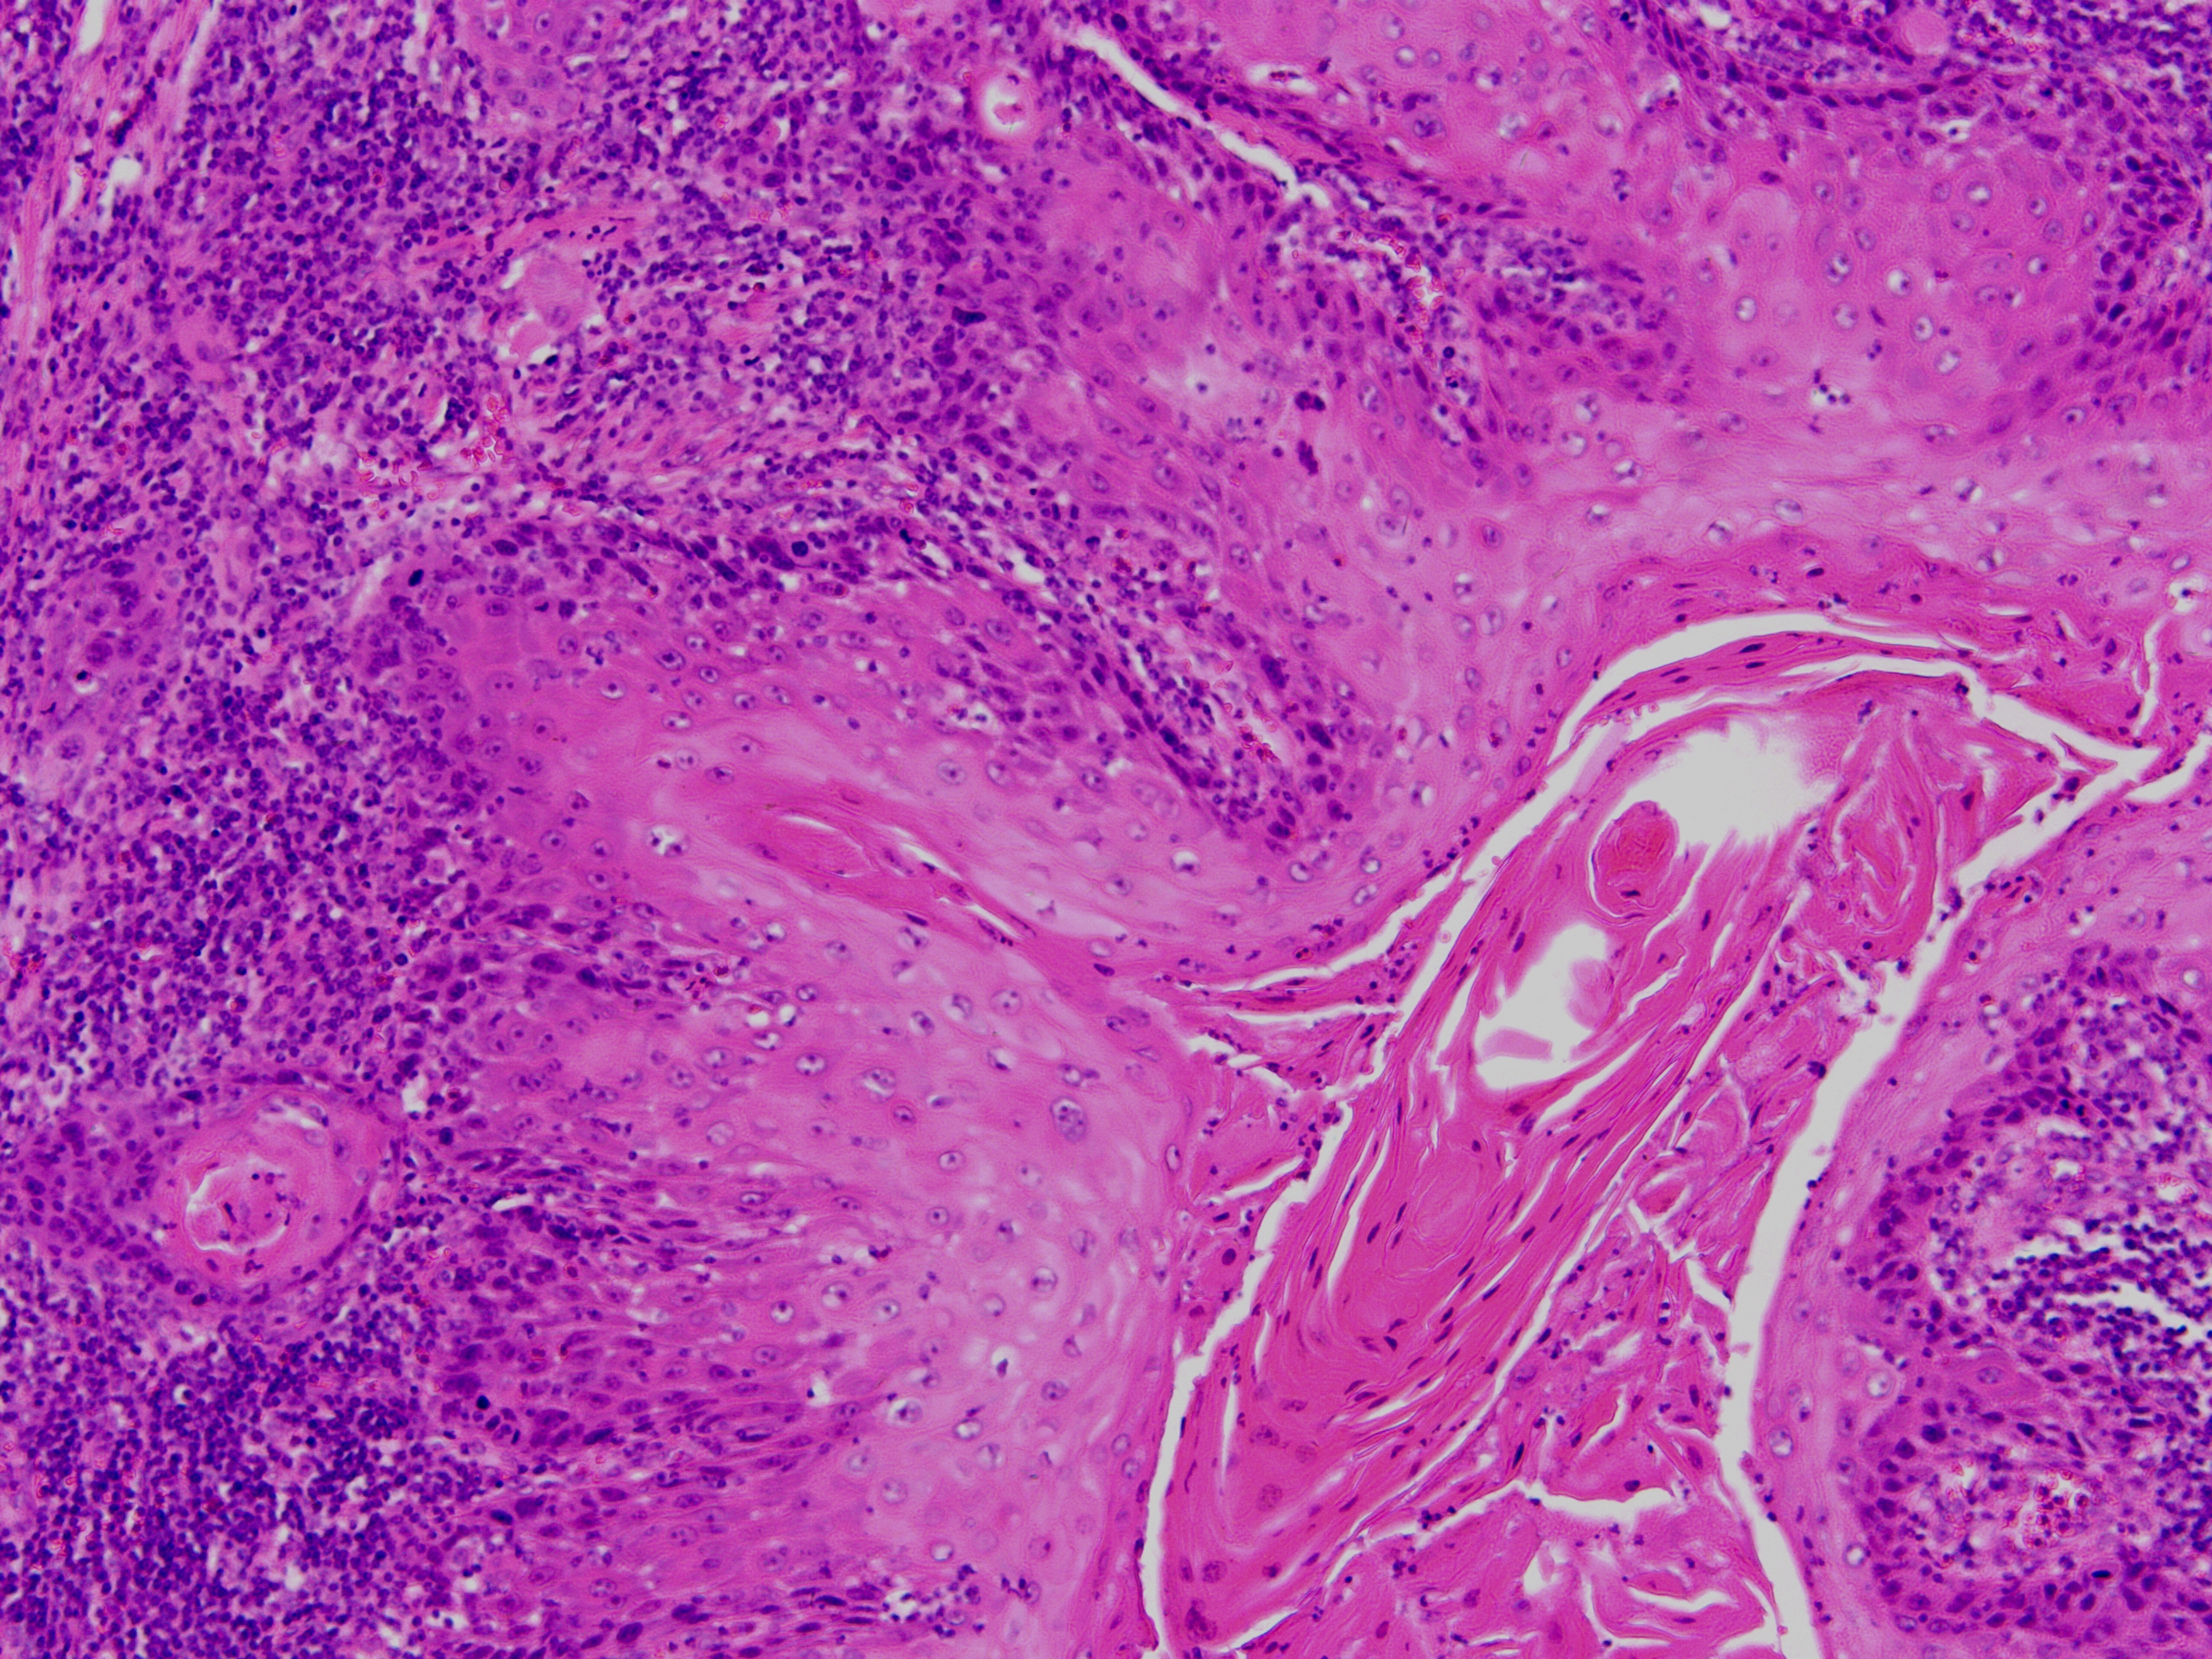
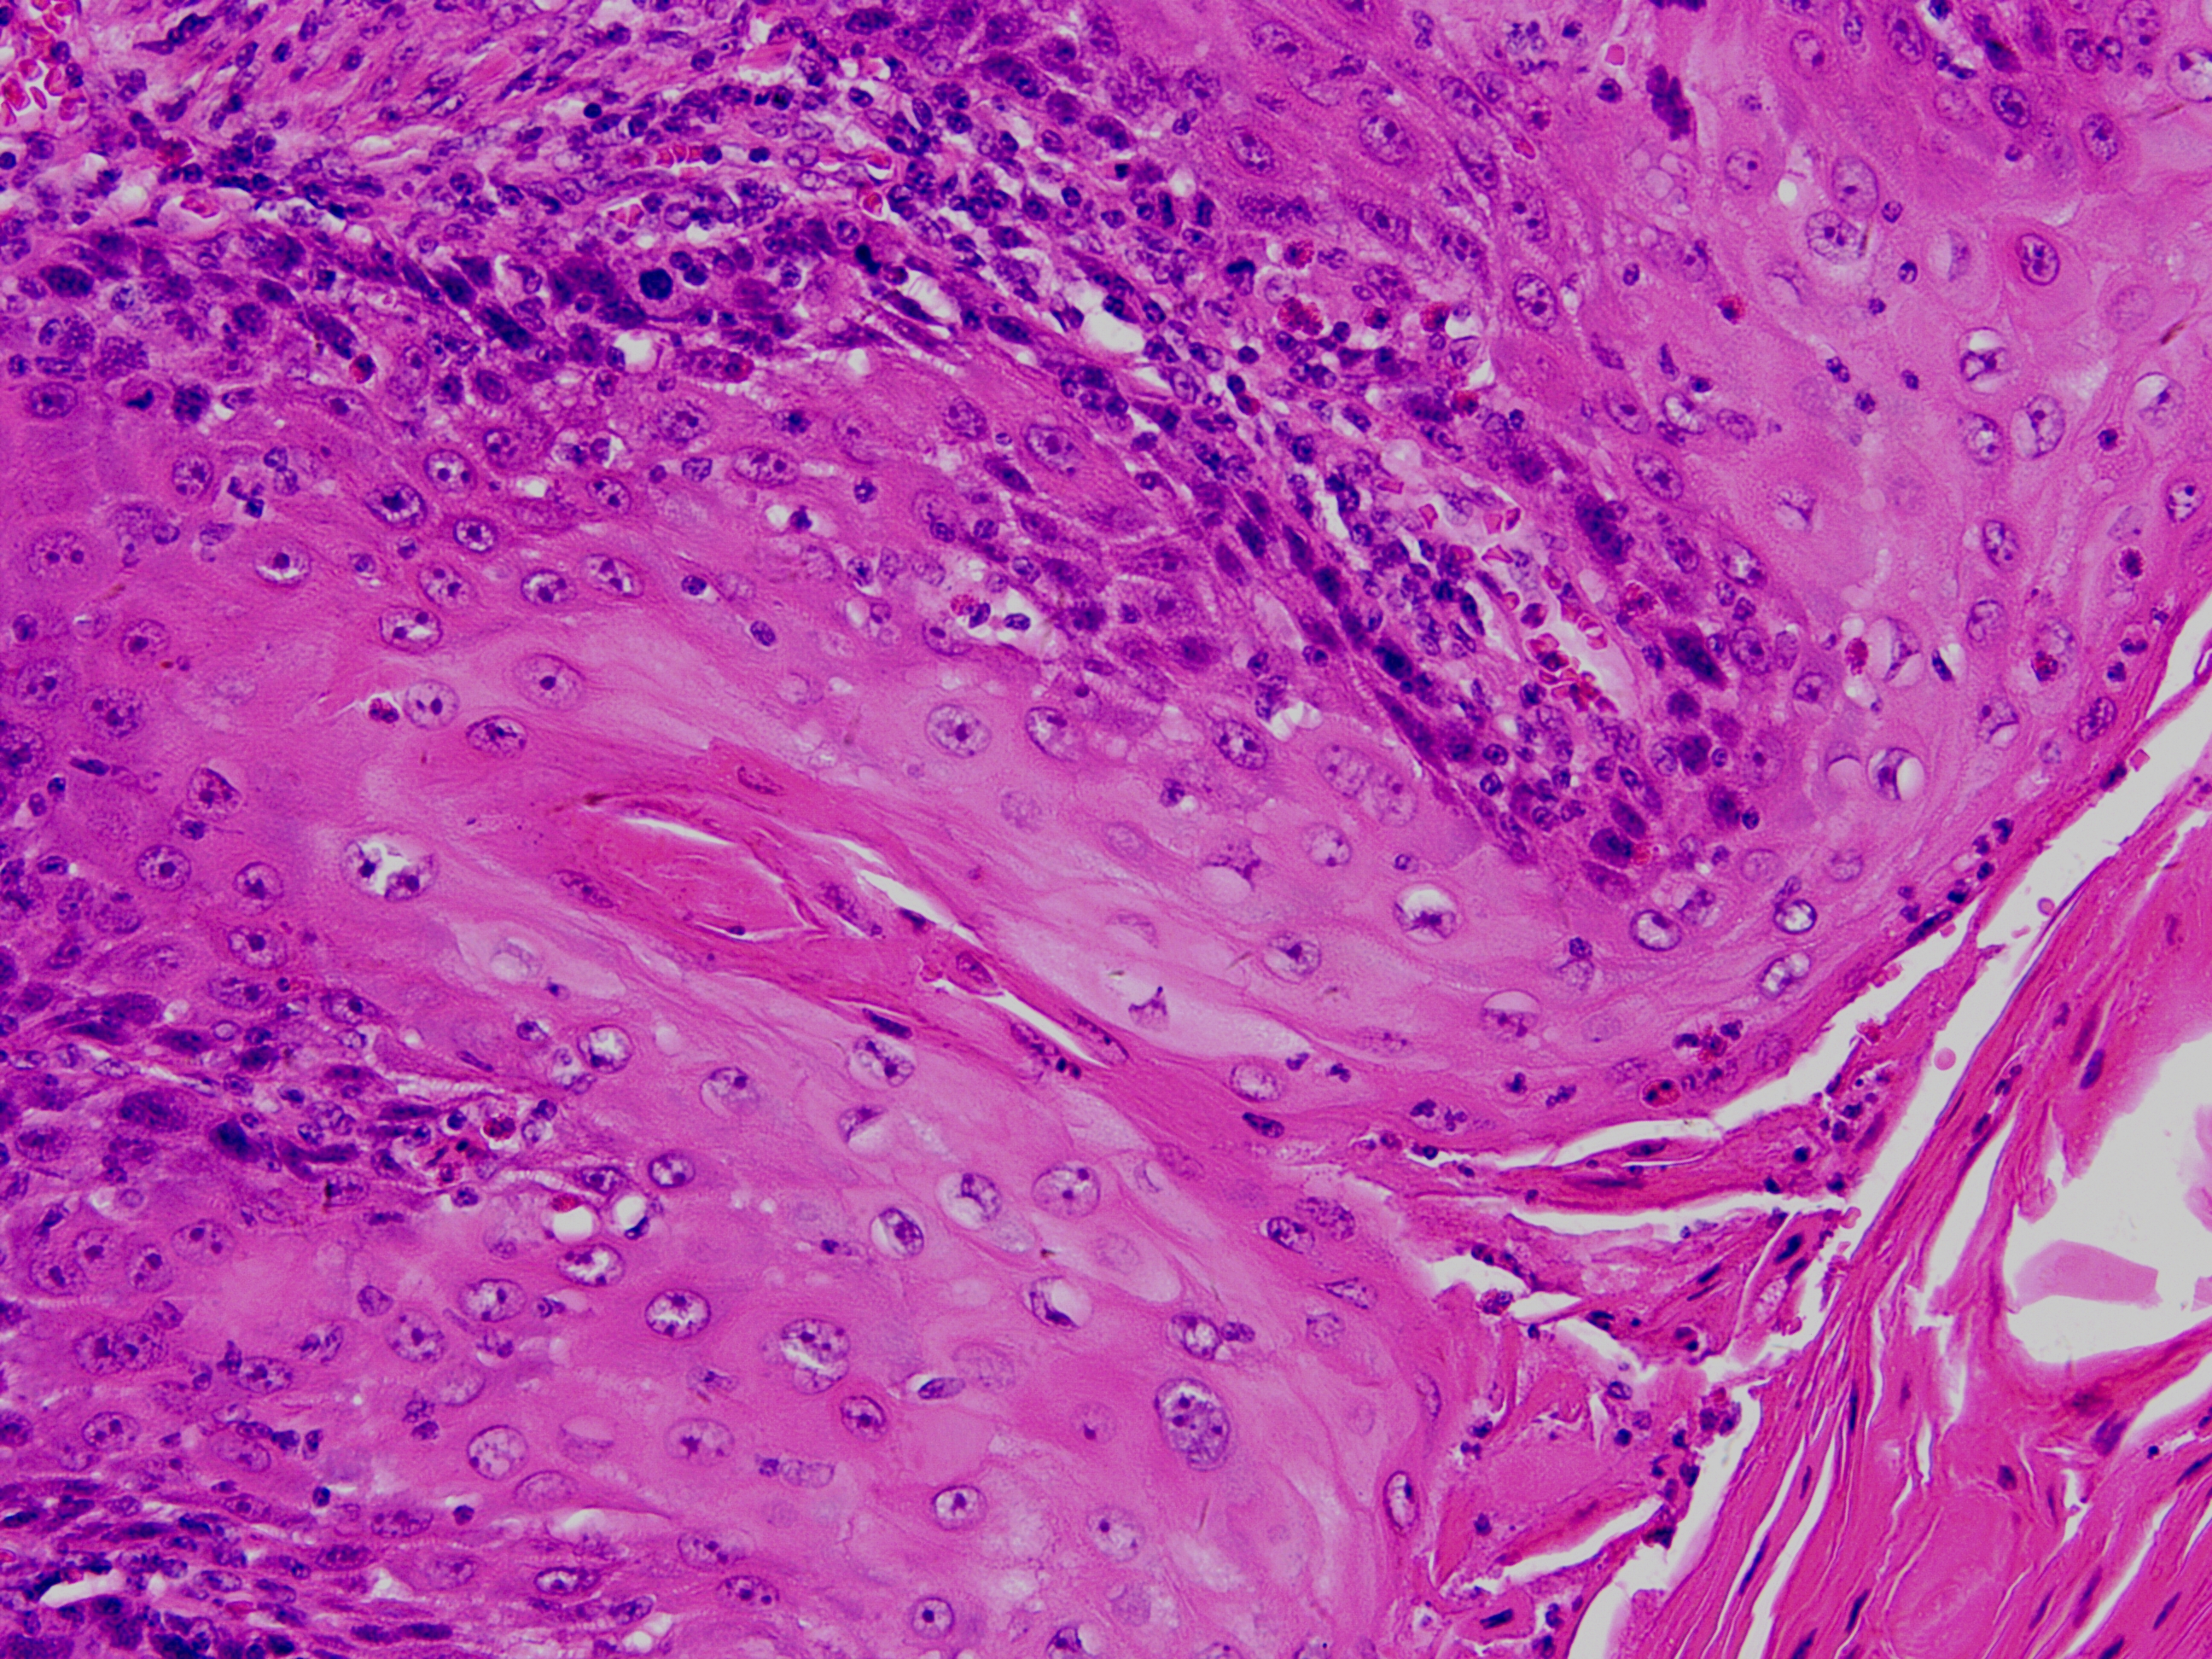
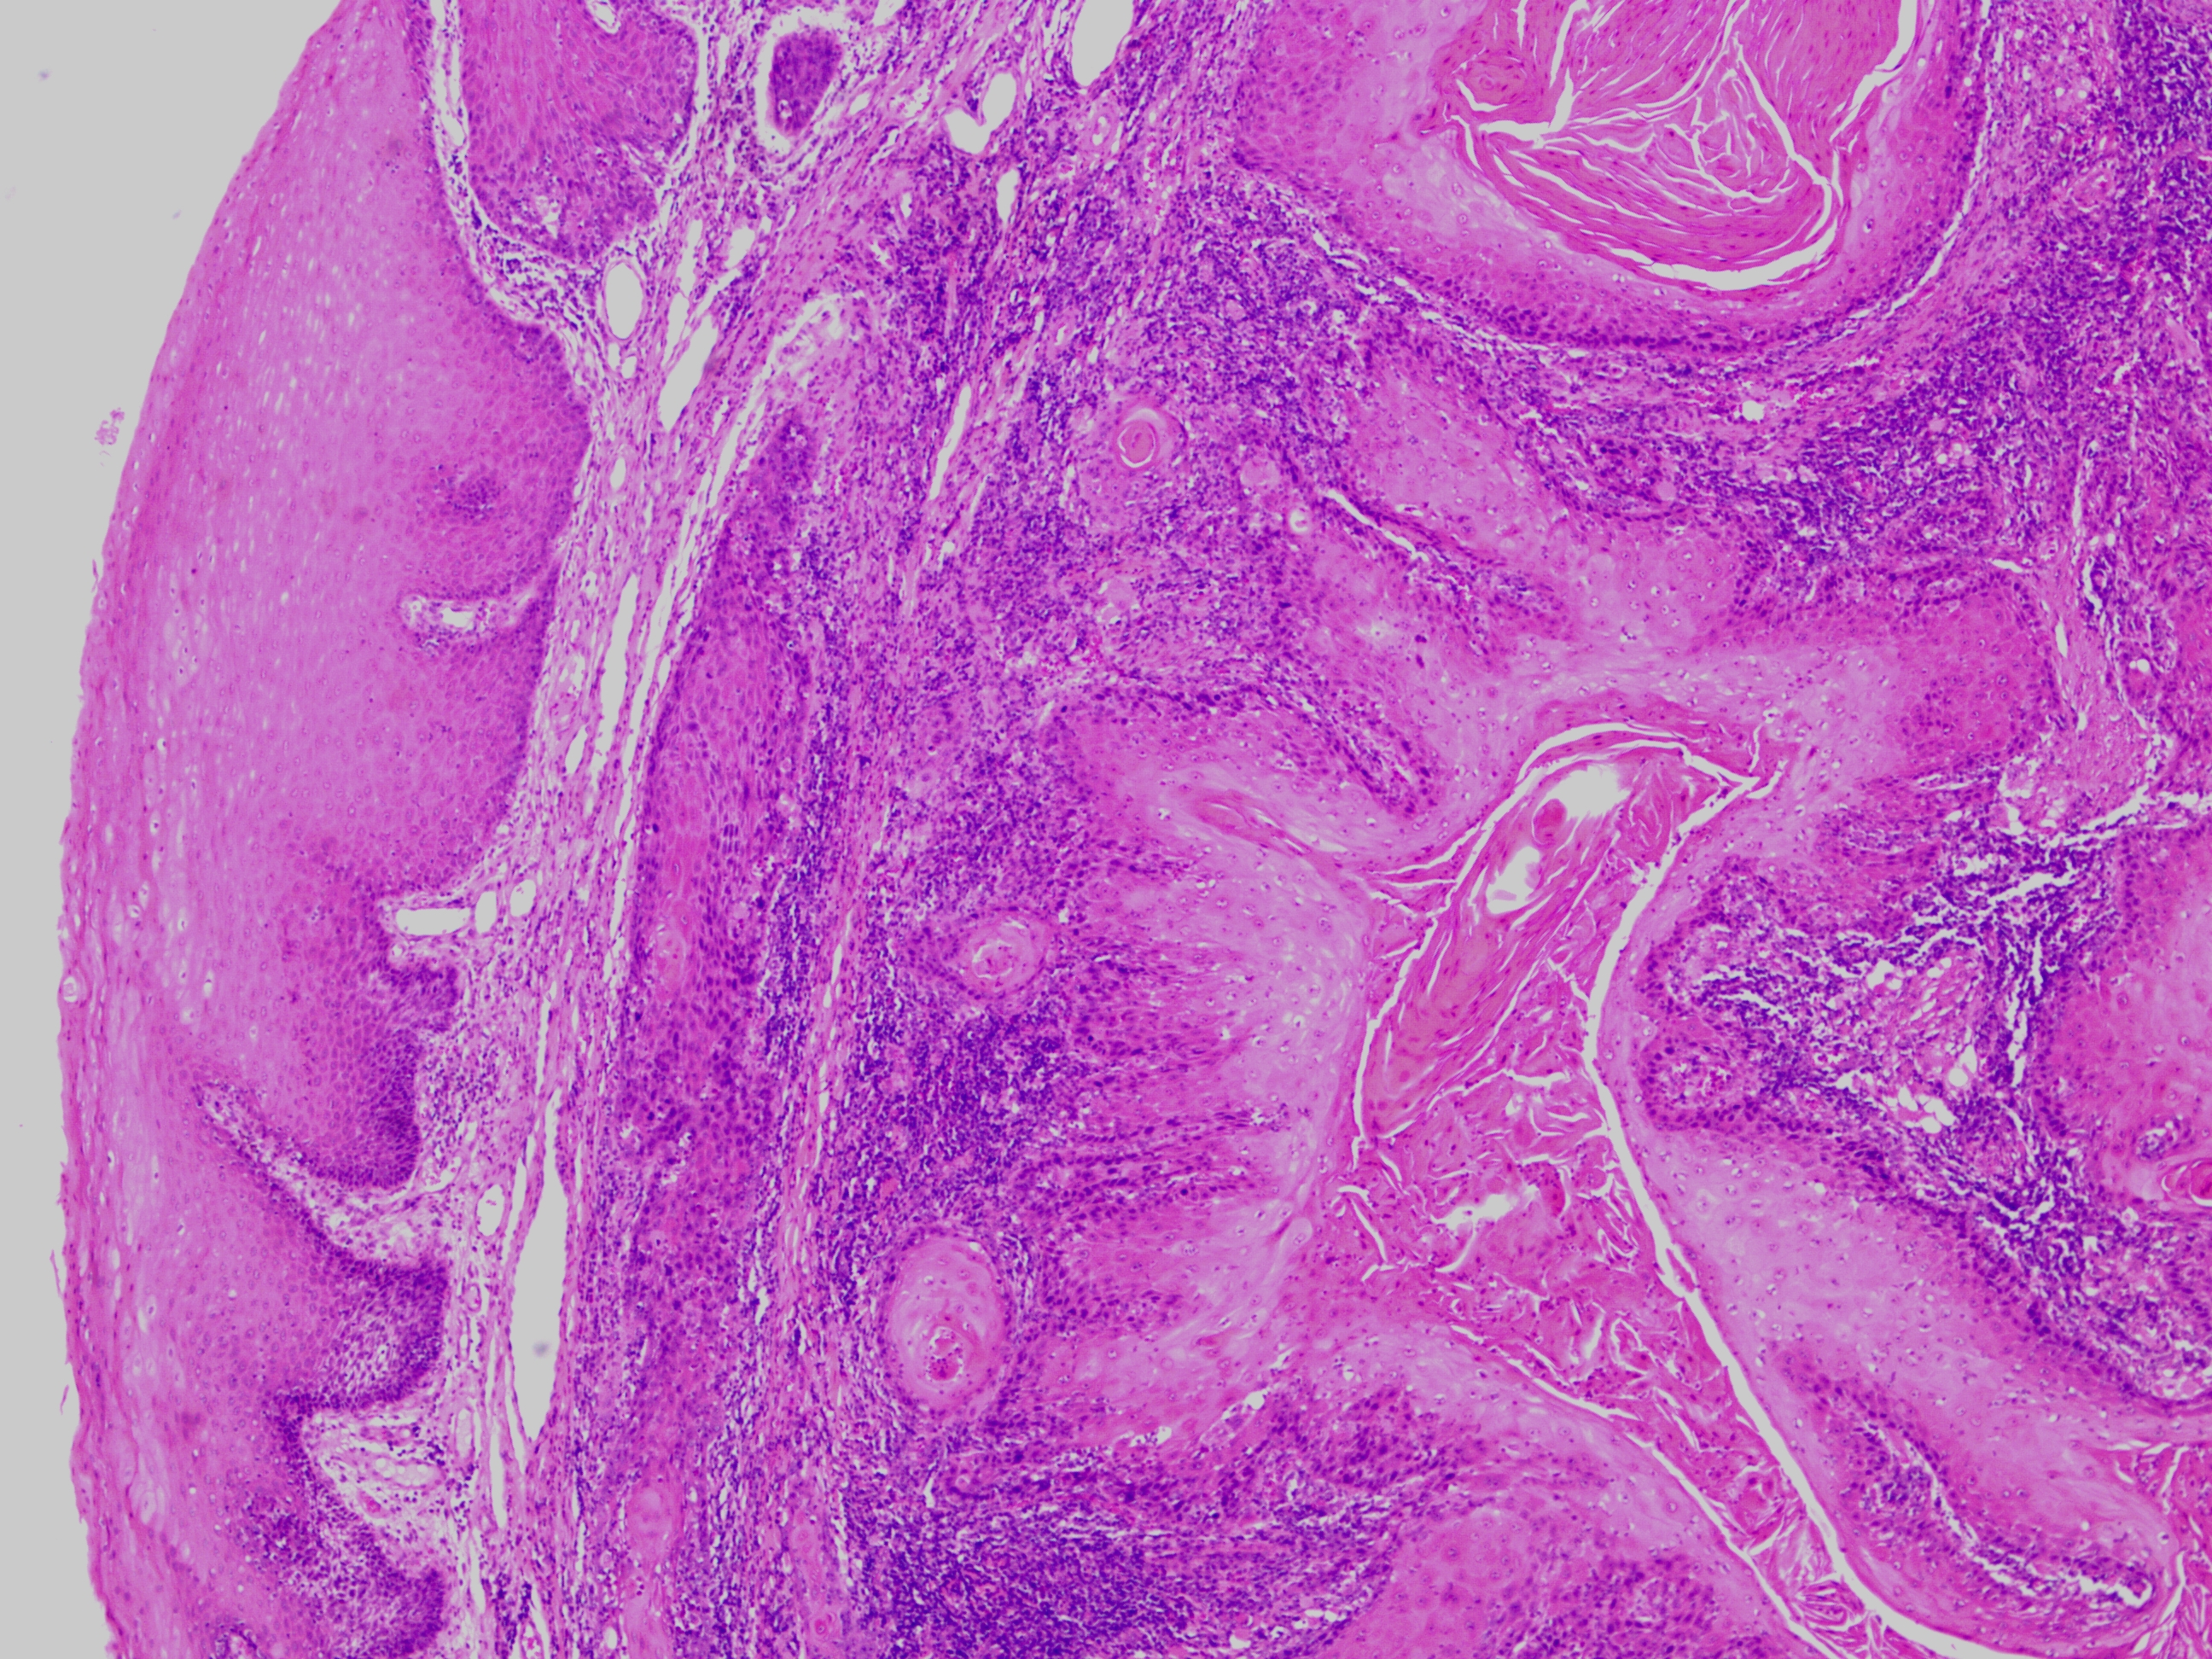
Paraffin section from the tongue, H&E: three microscope photos from the lesion using 10x, 20x and 4x objectives, in that order.
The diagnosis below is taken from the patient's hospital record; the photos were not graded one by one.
The recorded diagnosis is squamous cell carcinoma, moderately differentiated.